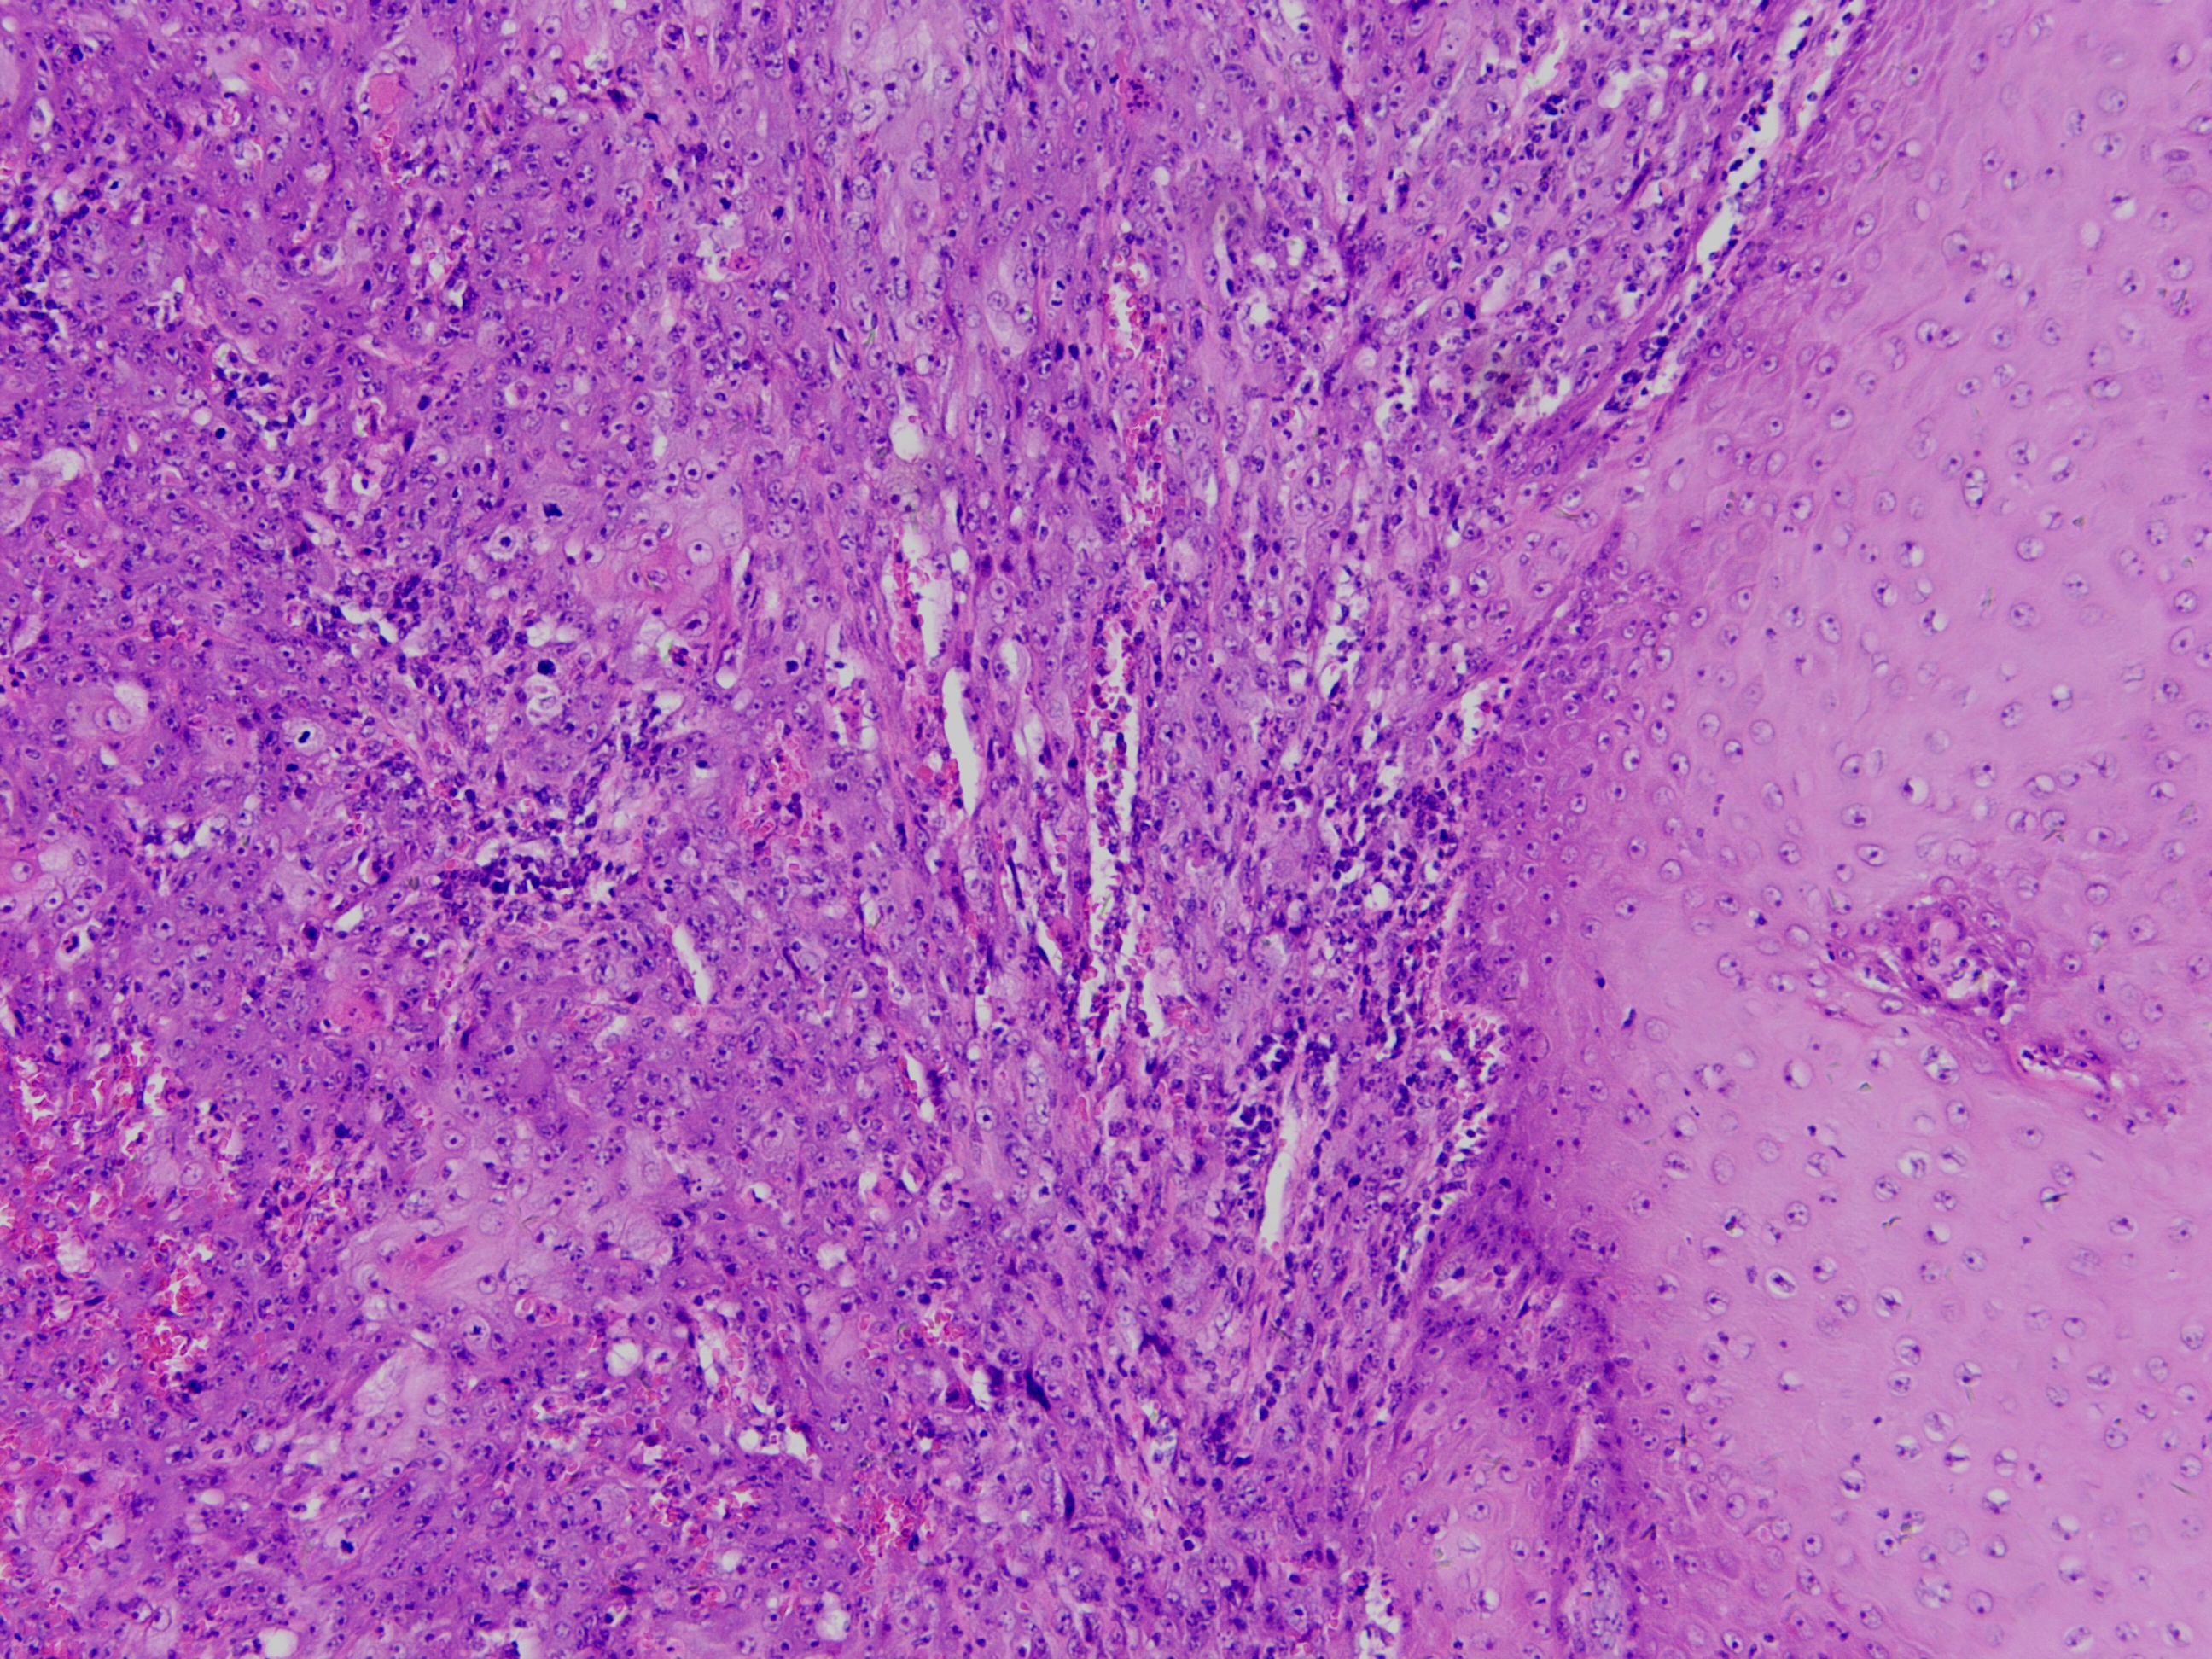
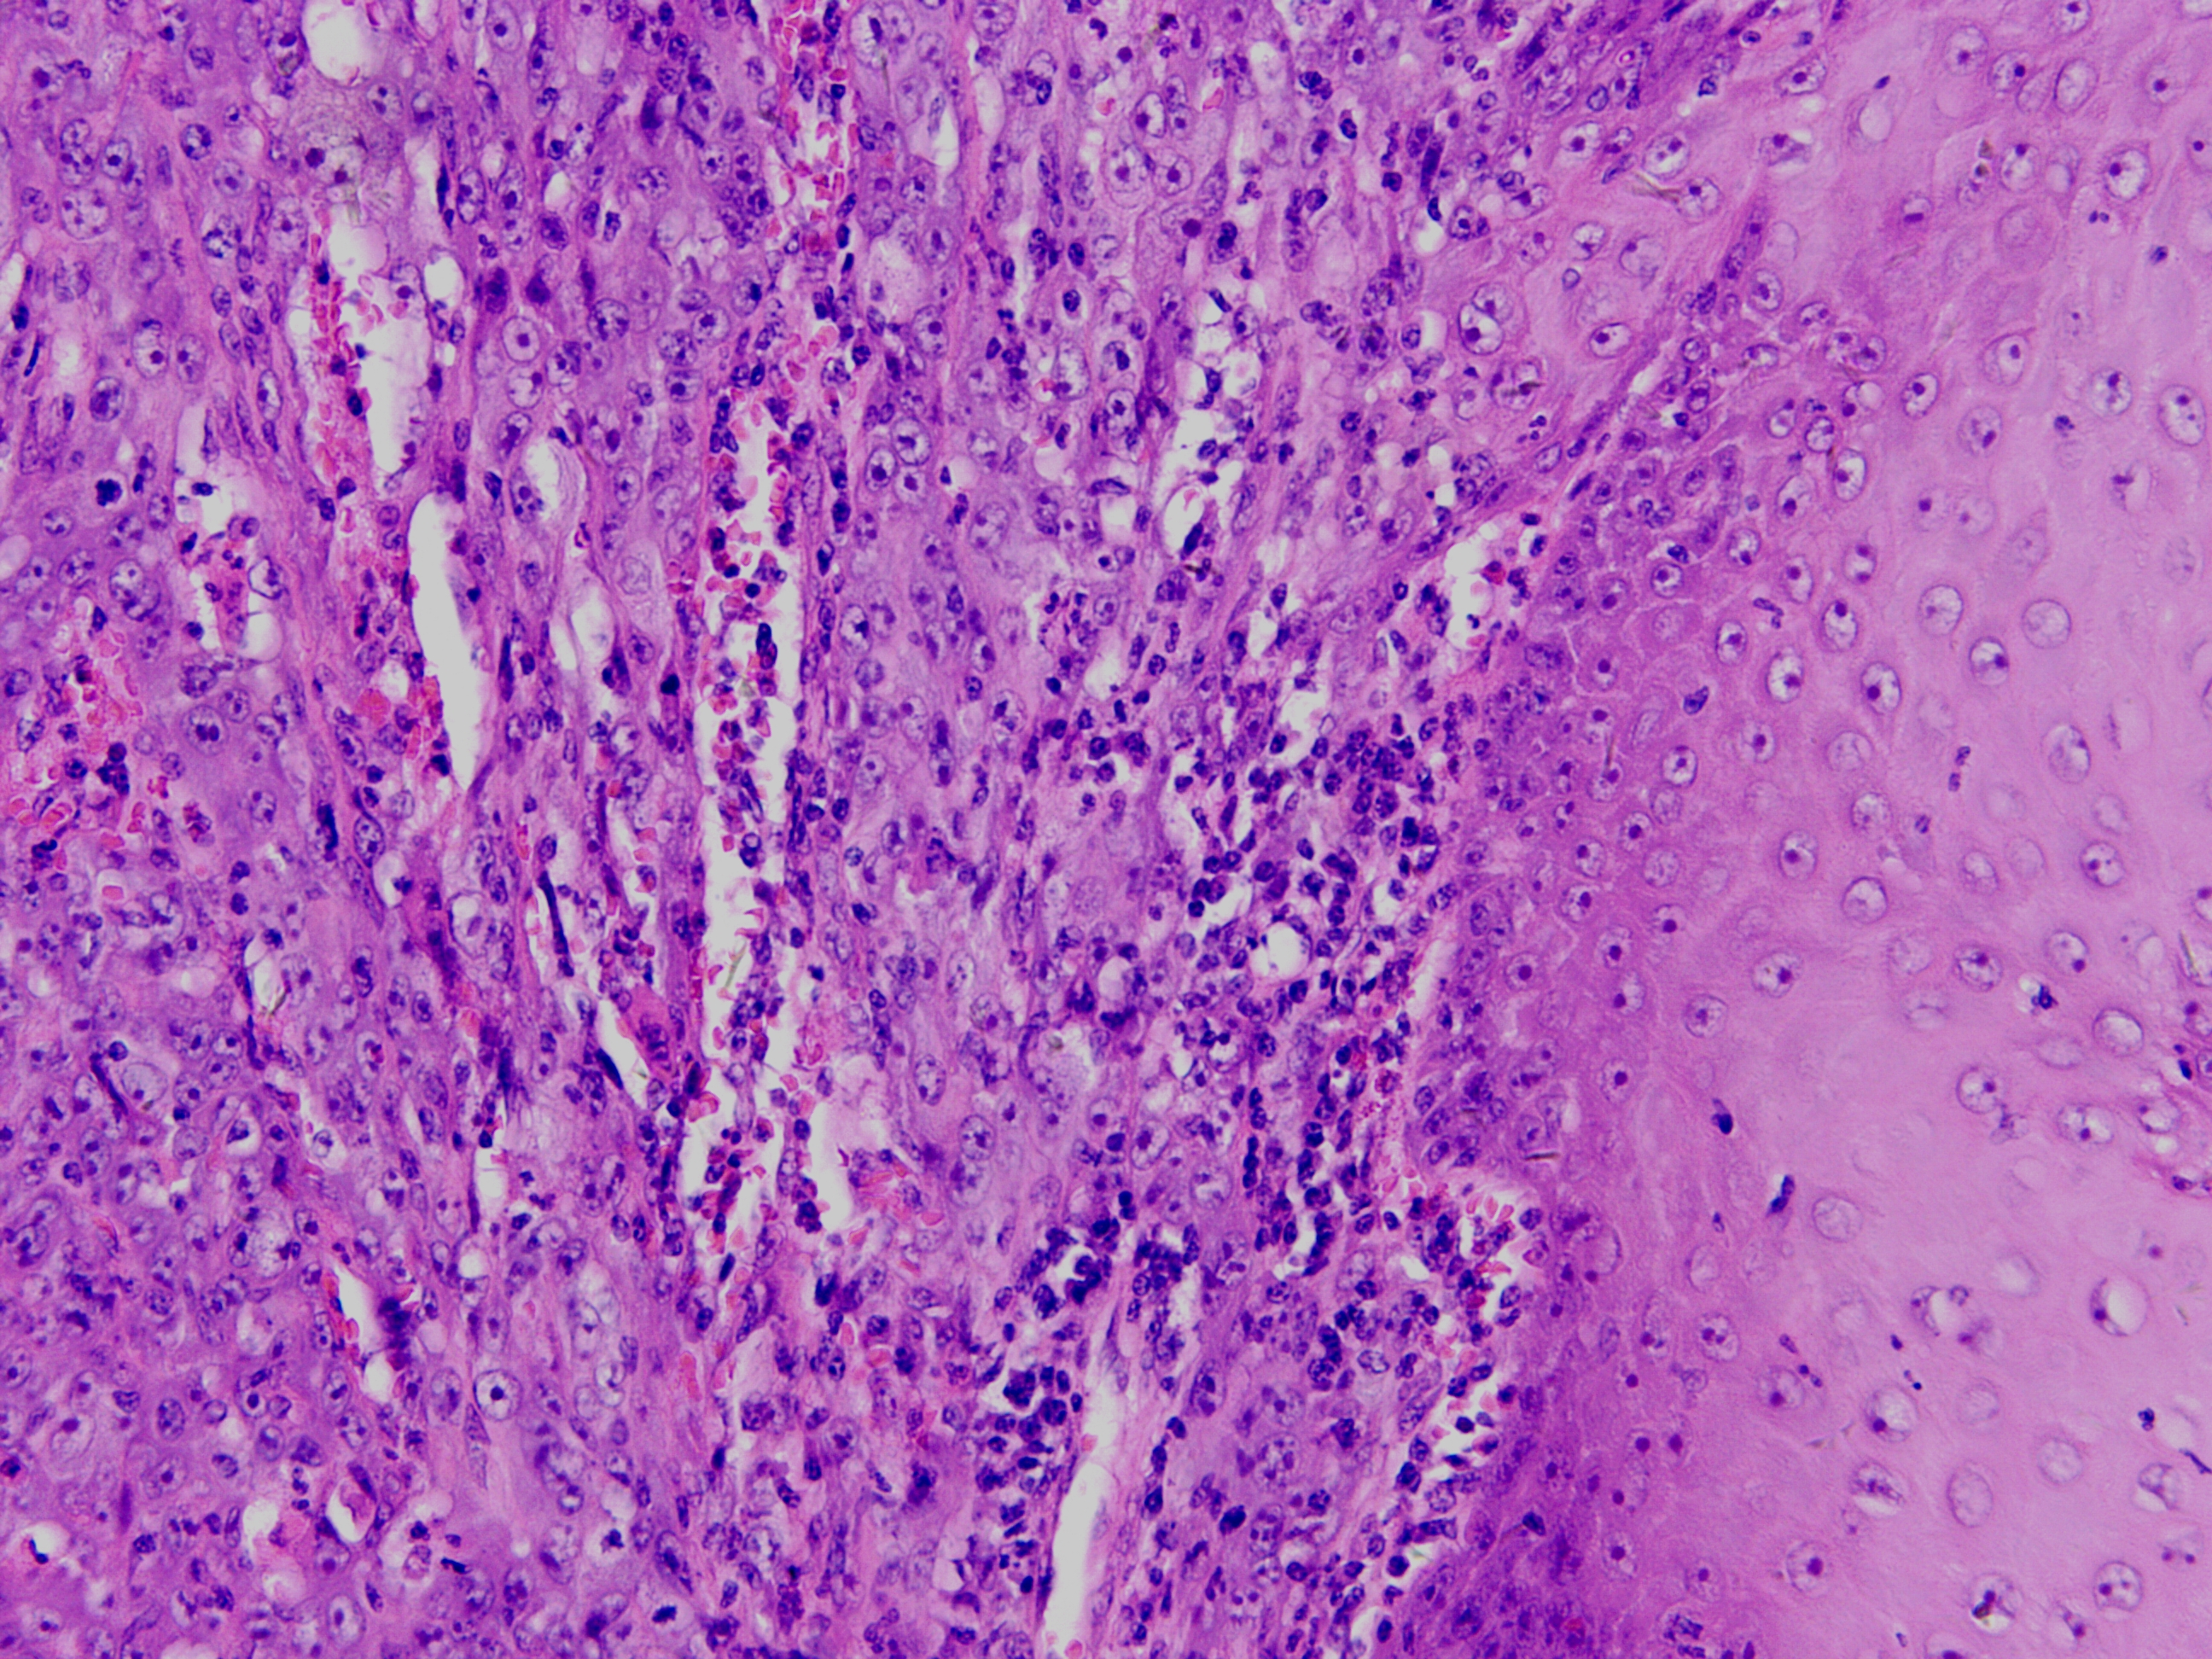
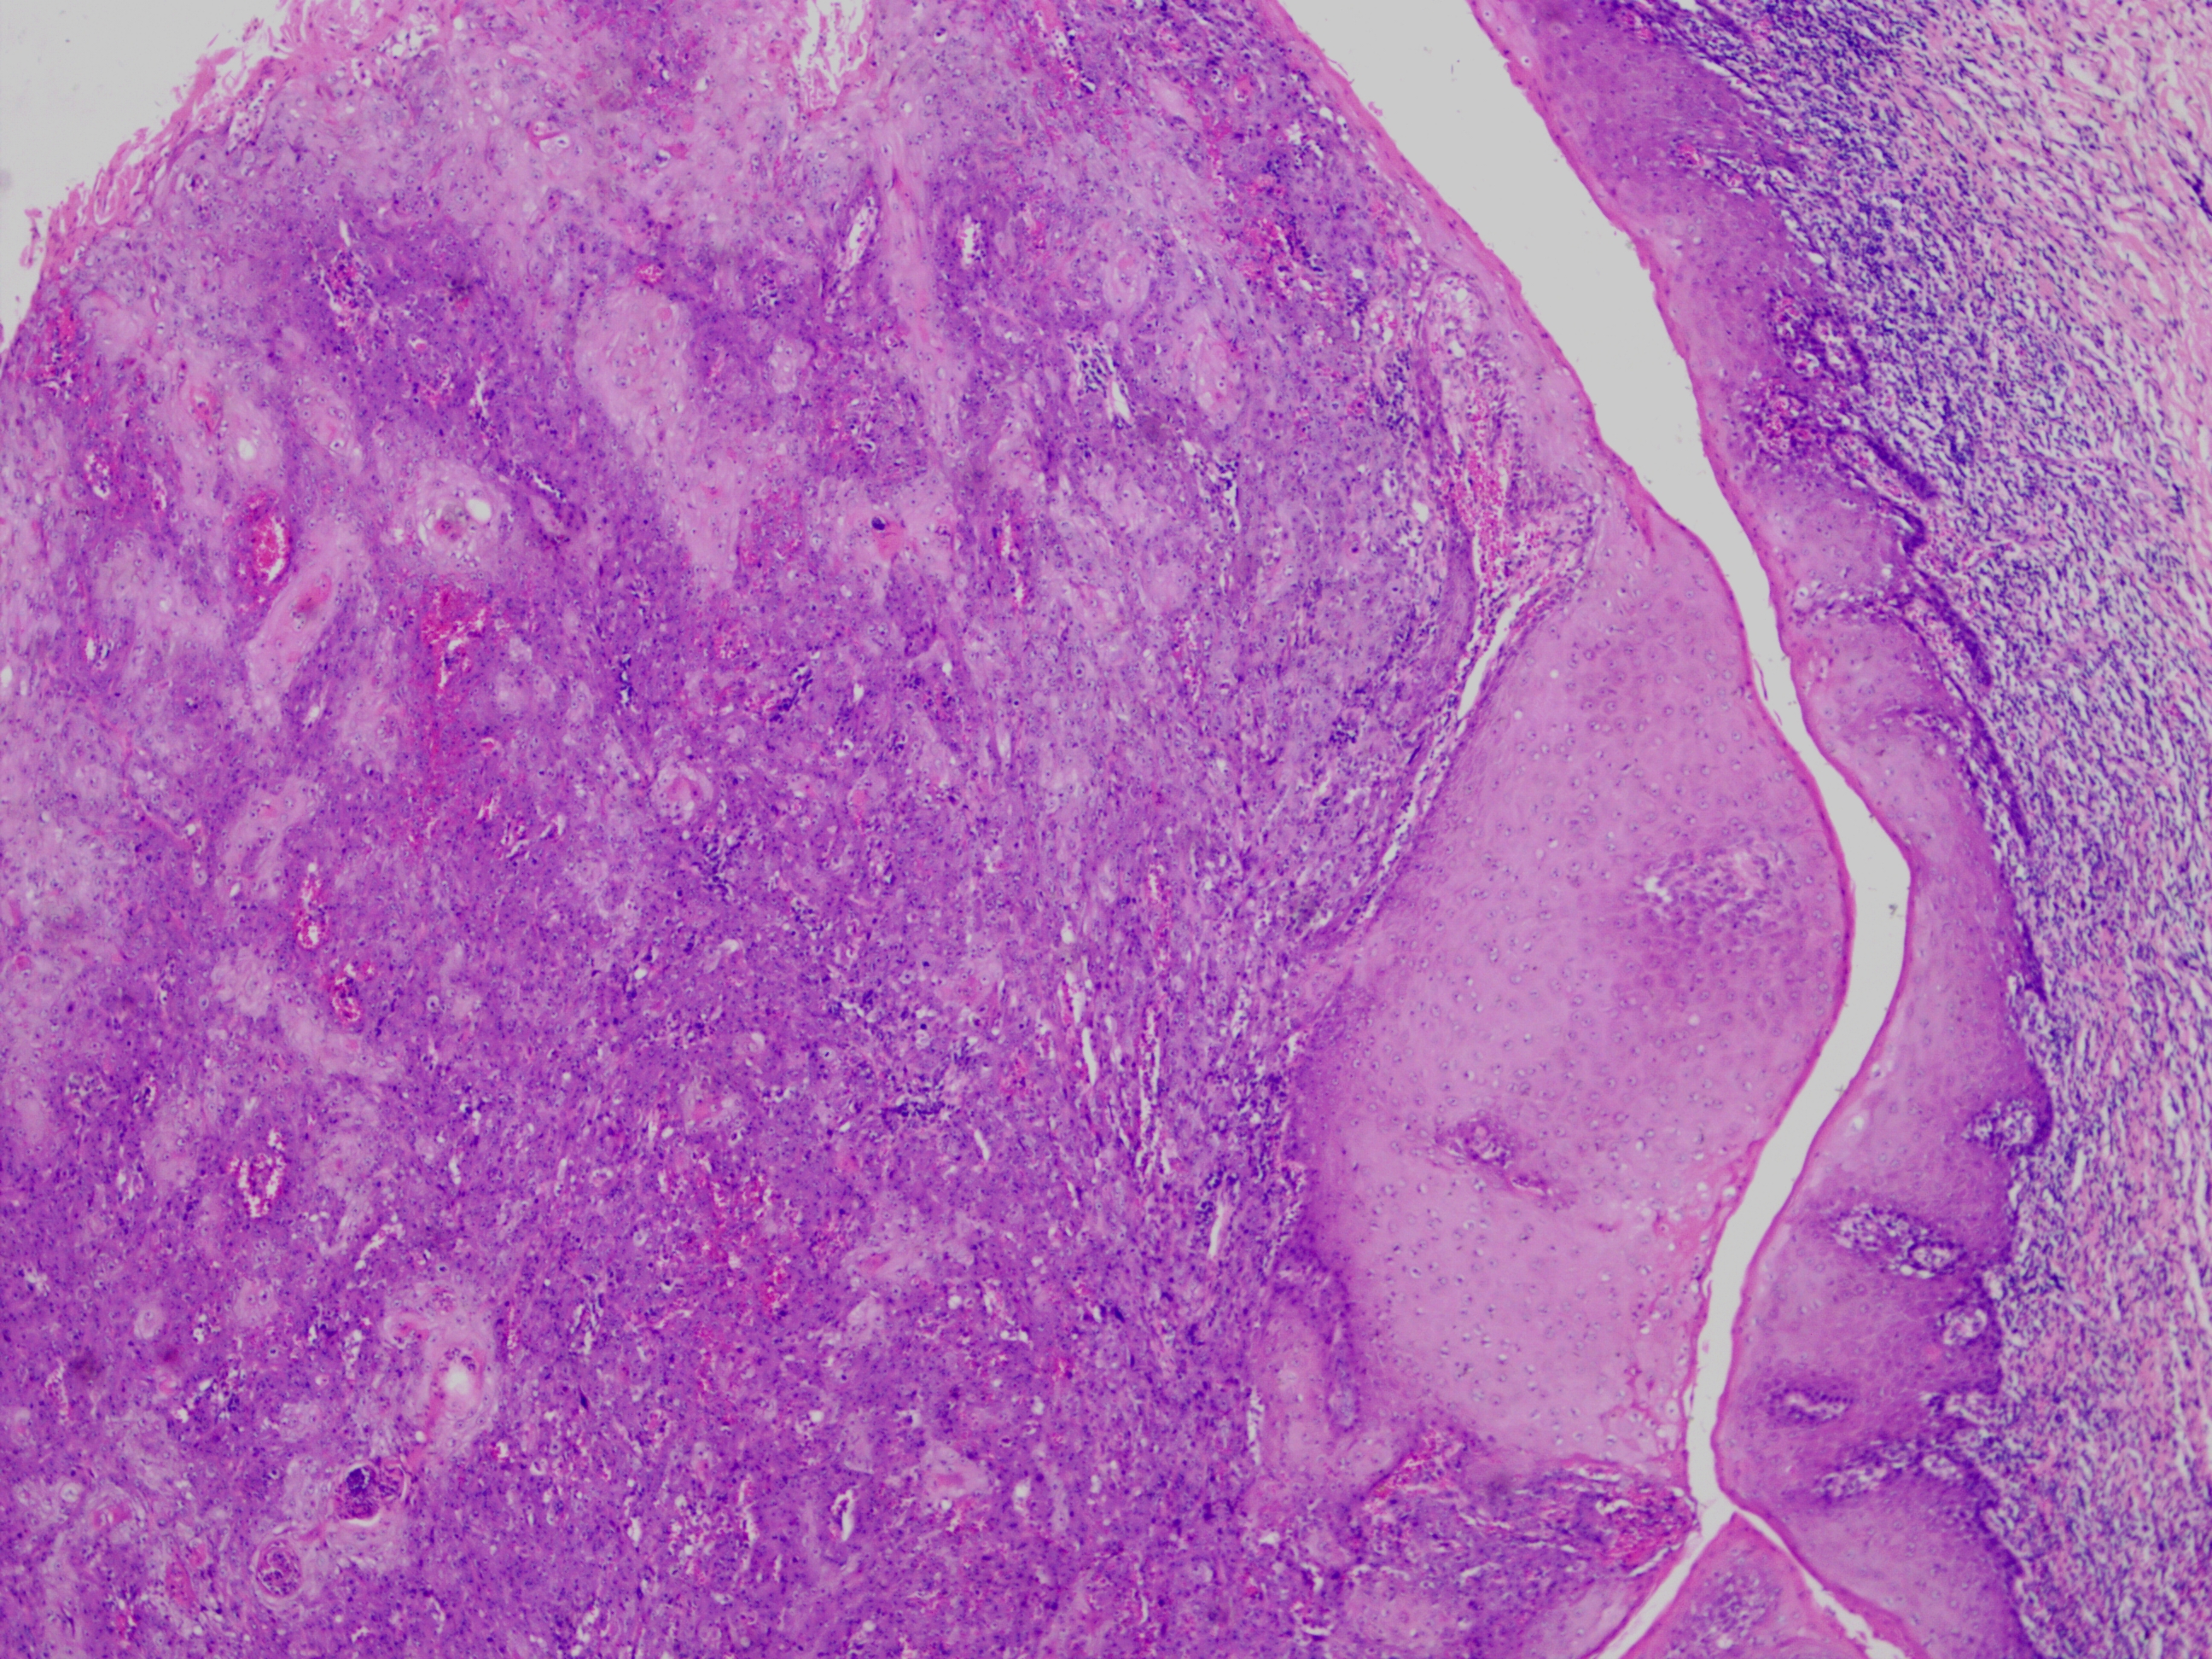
Histology of a lesion of the gingiva or jaw (H&E). The pathologist photographed the lesion at ×100, ×200 and ×40, in that order.
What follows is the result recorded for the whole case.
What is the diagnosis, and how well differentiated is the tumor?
Squamous cell carcinoma, well differentiated.